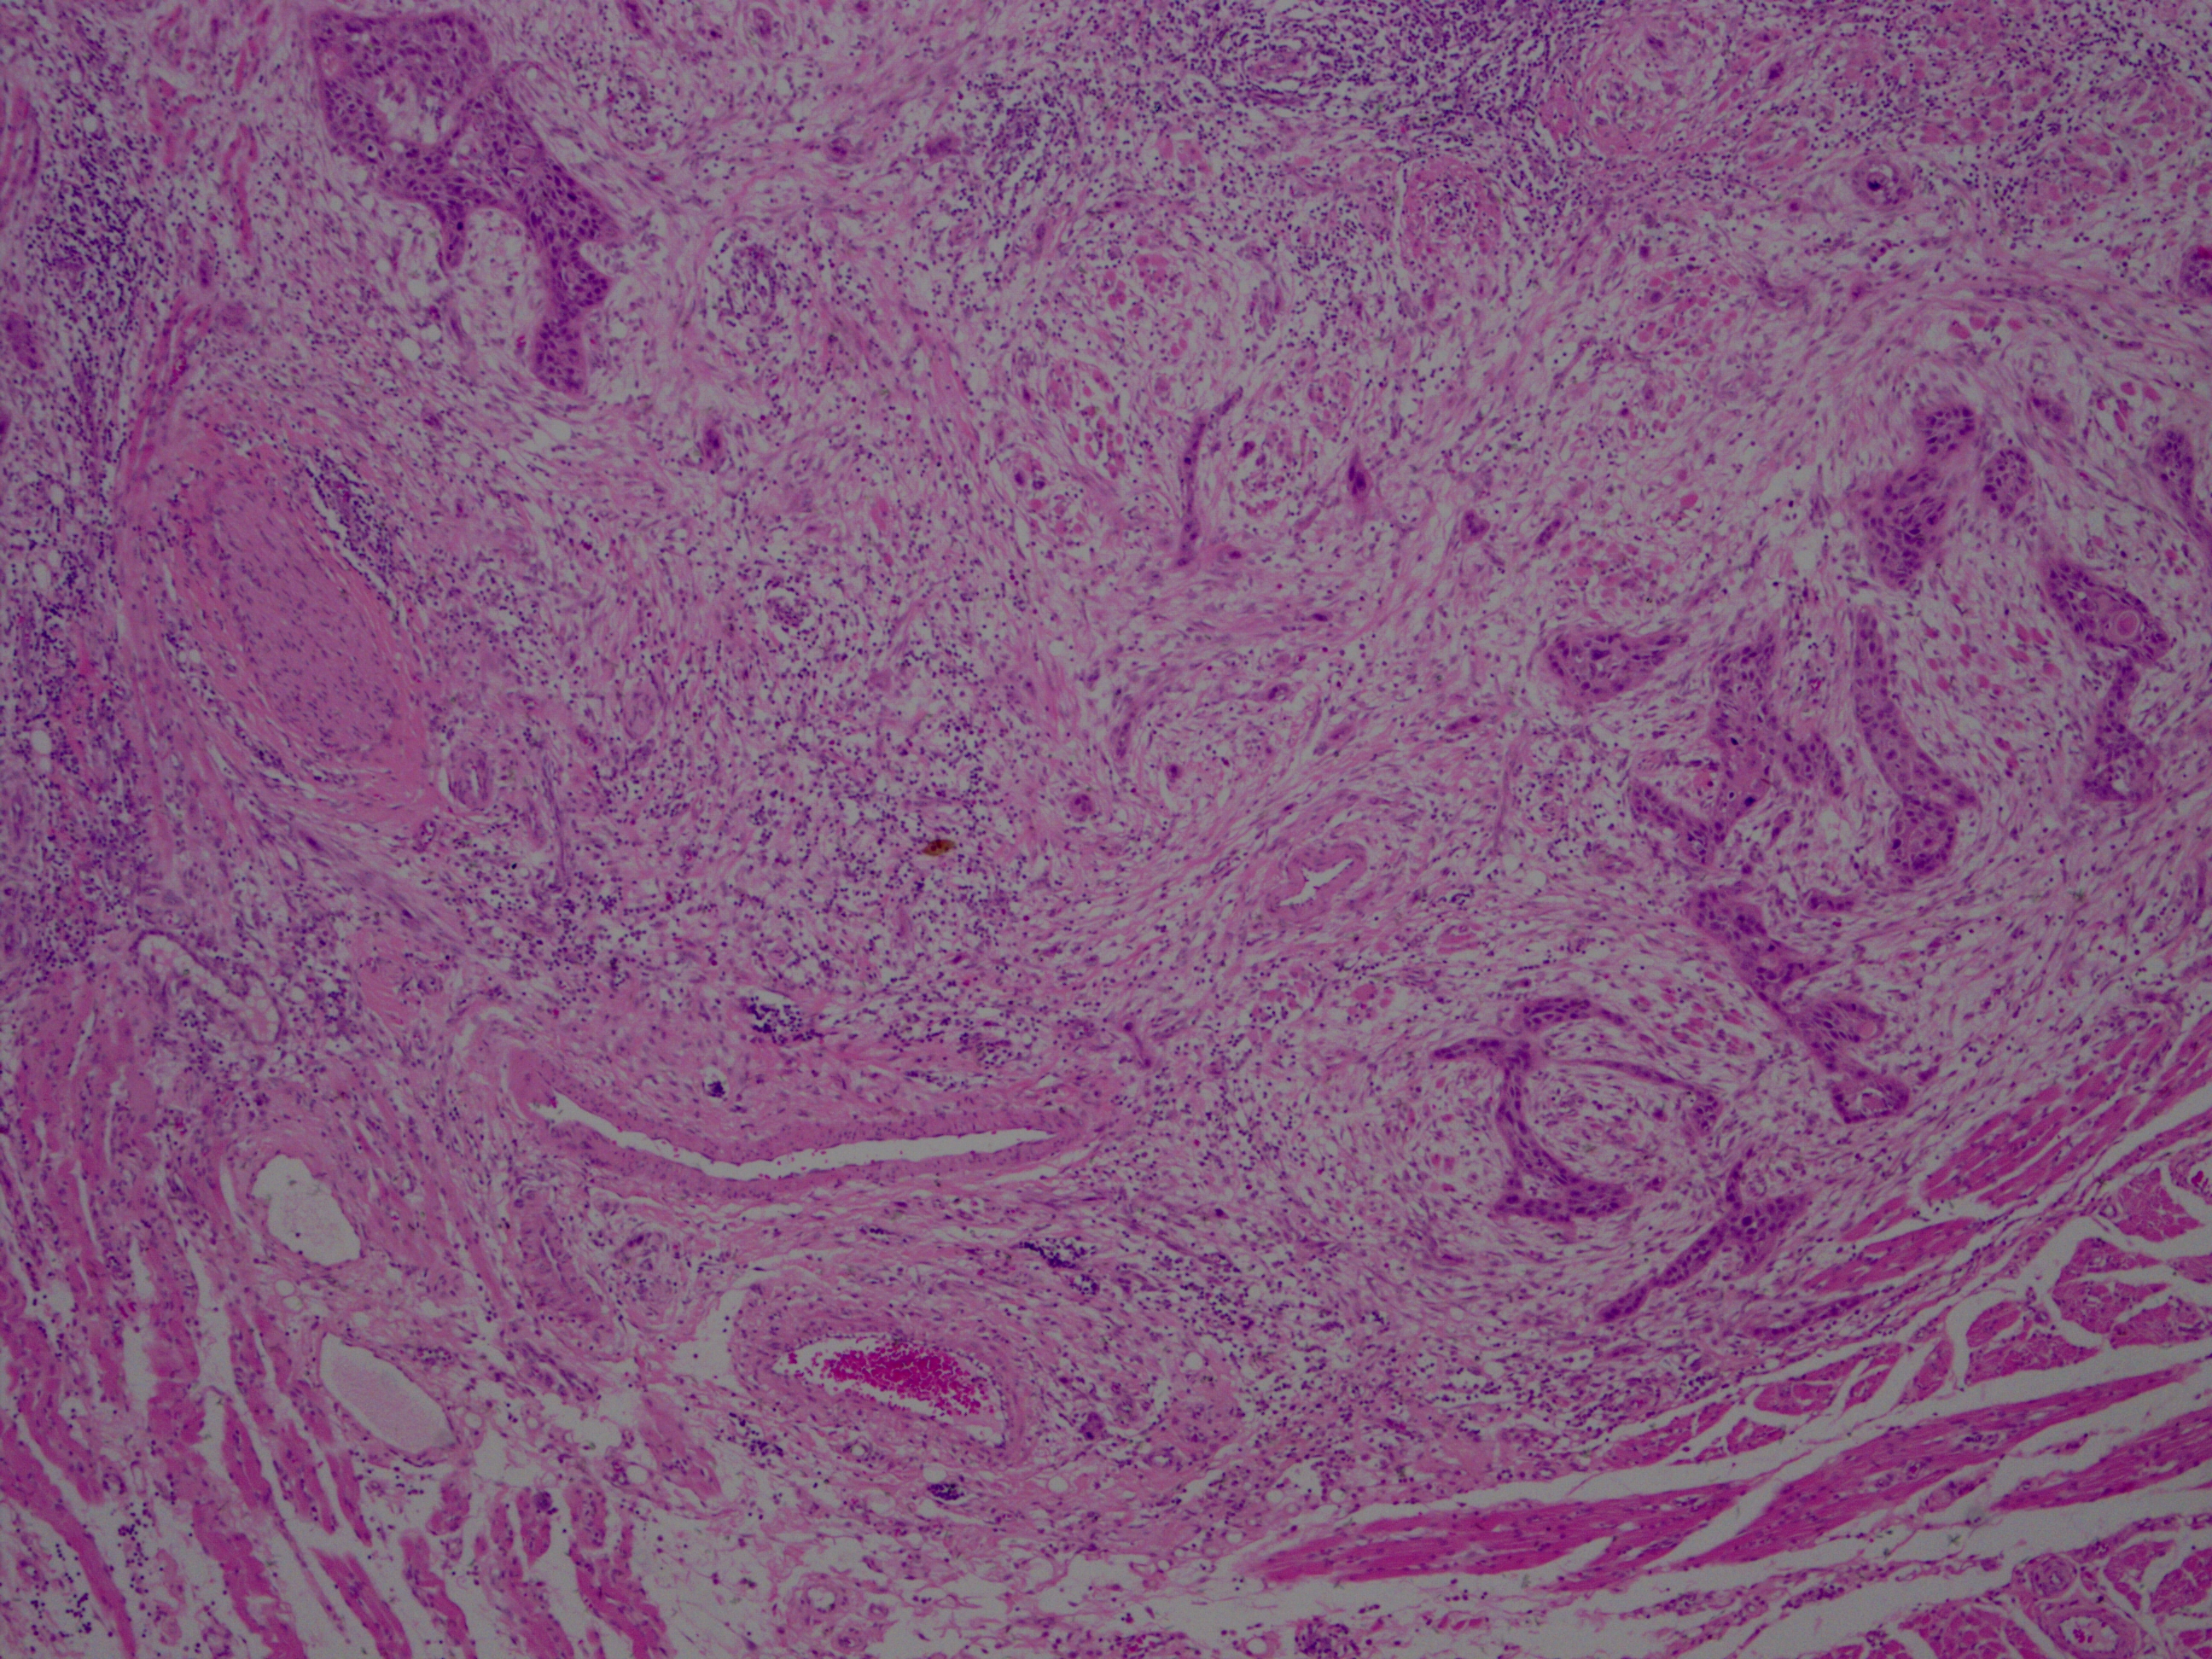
(H&E, total magnification 40×)
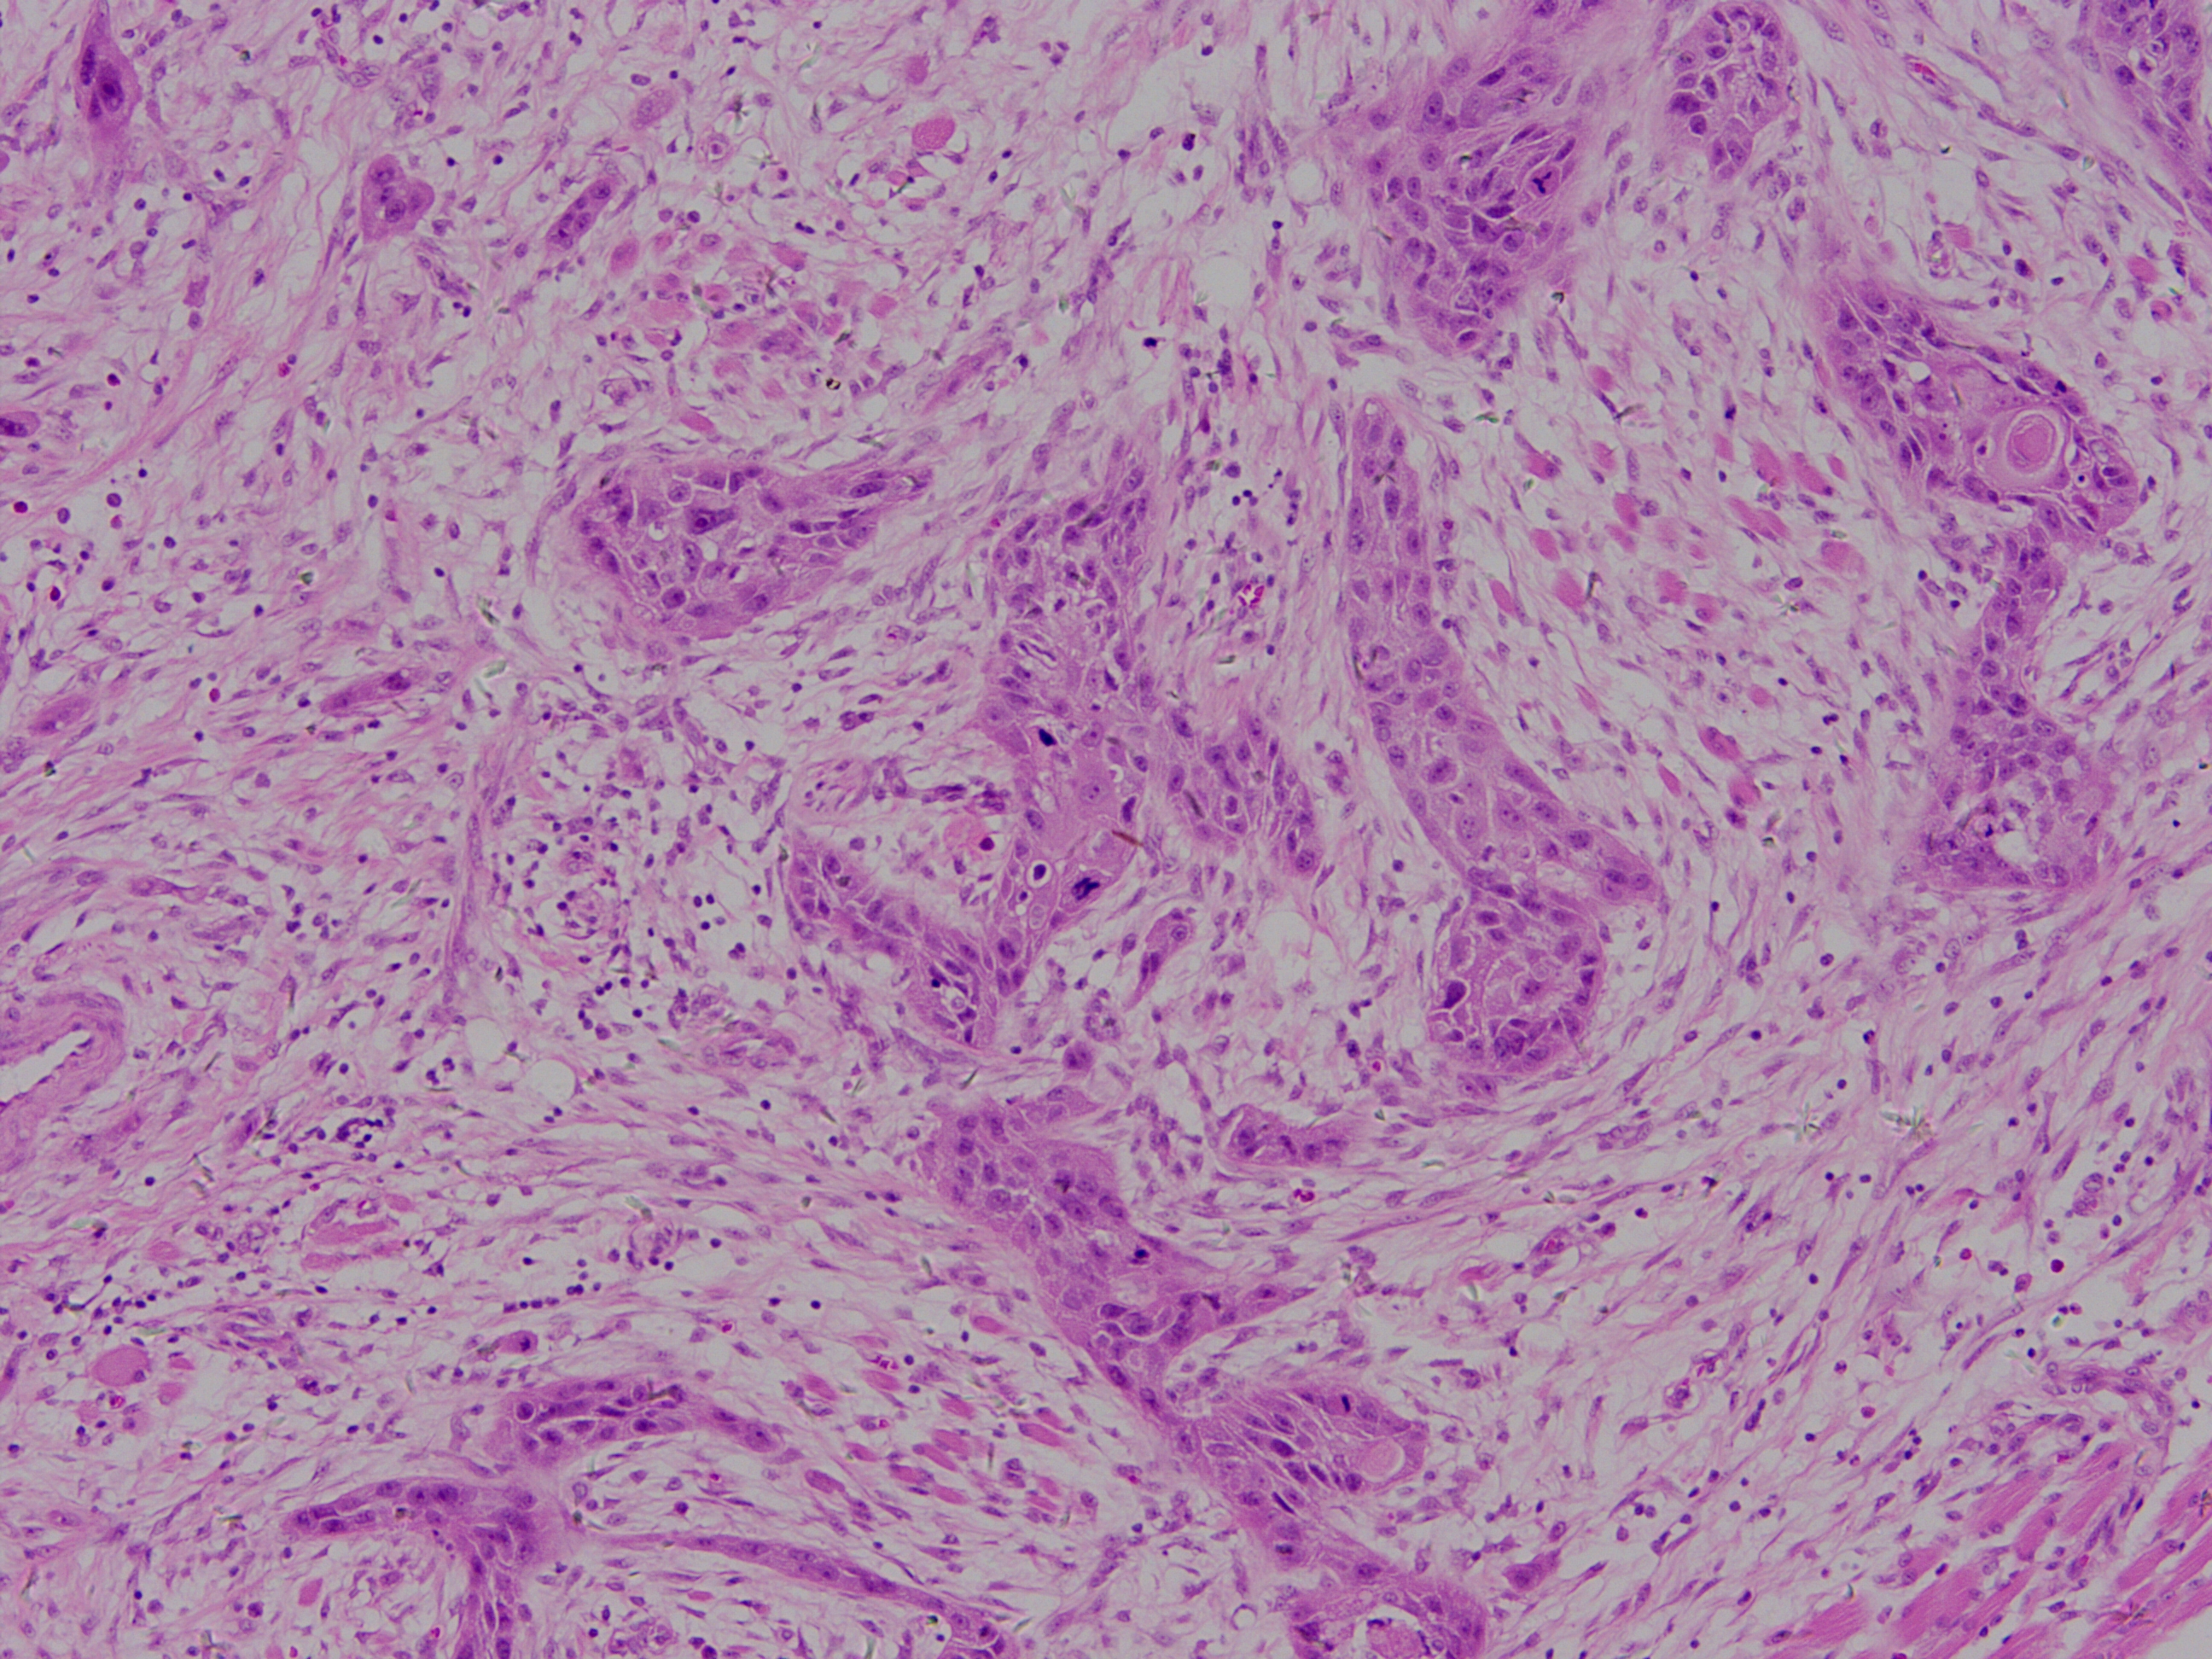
(H&E, total magnification 100×)
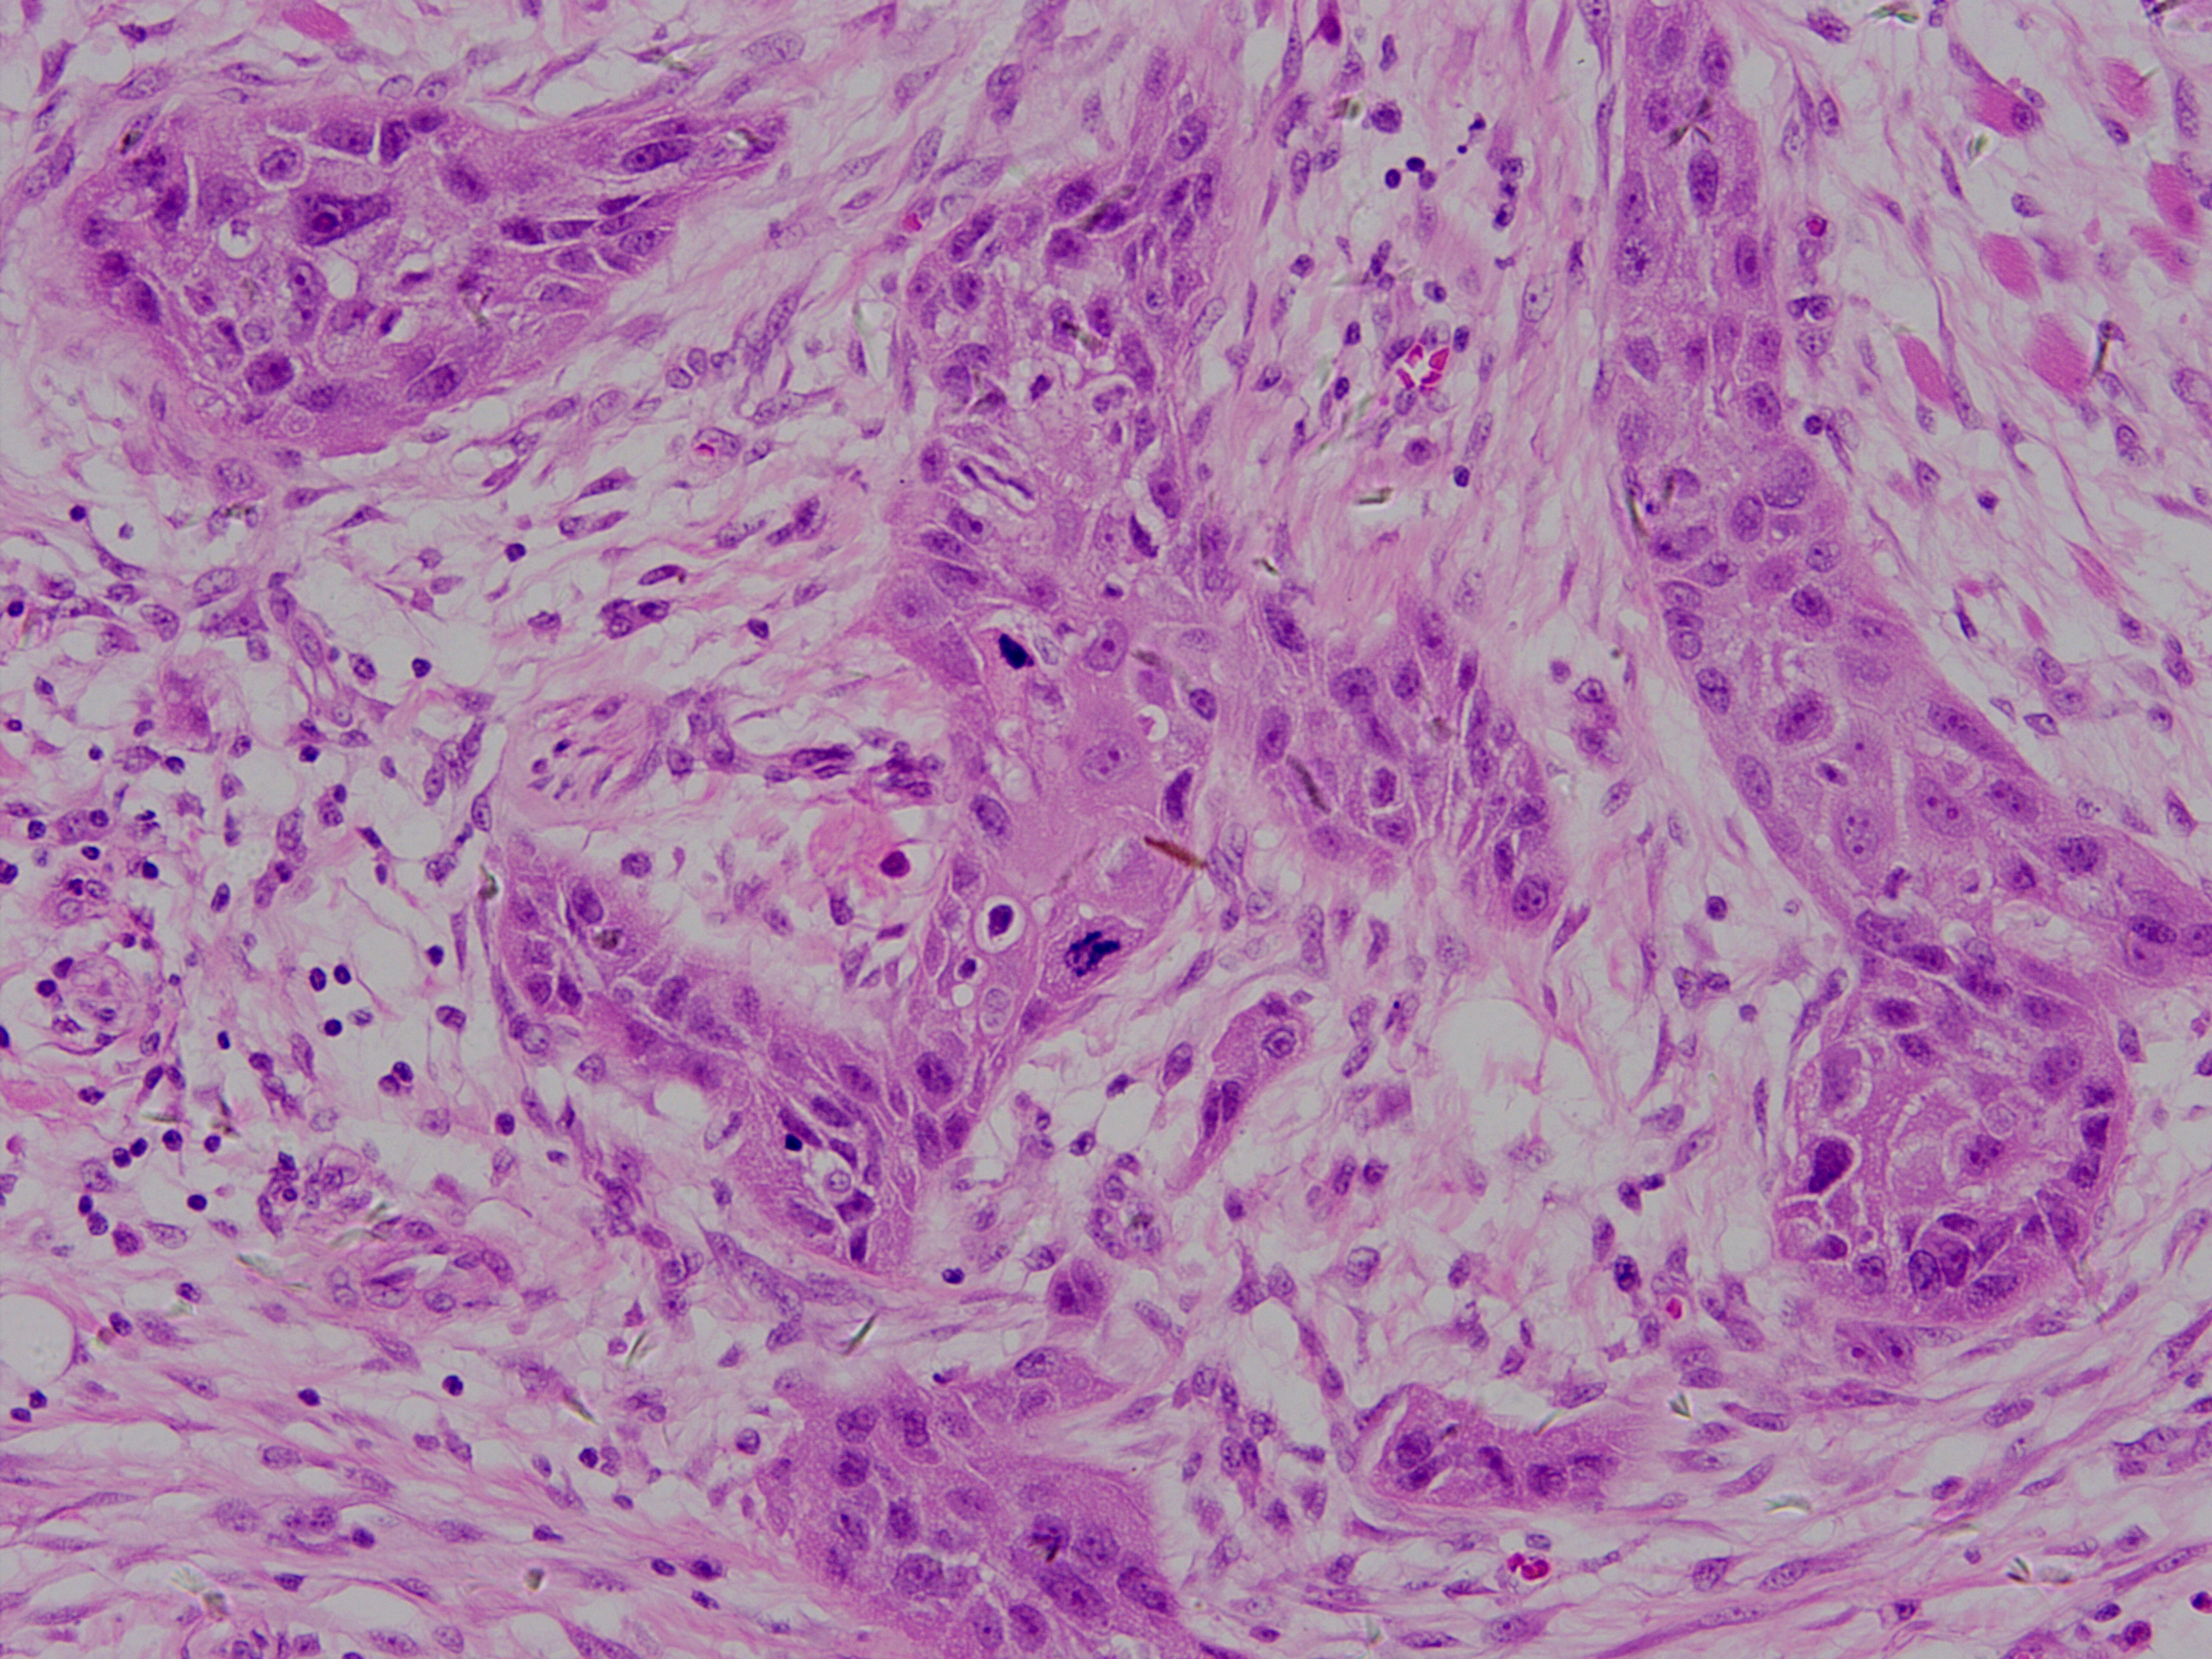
(H&E, total magnification 200×)
Three views of one area: a lesion removed from the tongue, stained with H&E, showing the lesion.
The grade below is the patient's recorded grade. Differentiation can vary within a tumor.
The patient's tumor was reported as oral squamous cell carcinoma, moderately differentiated.